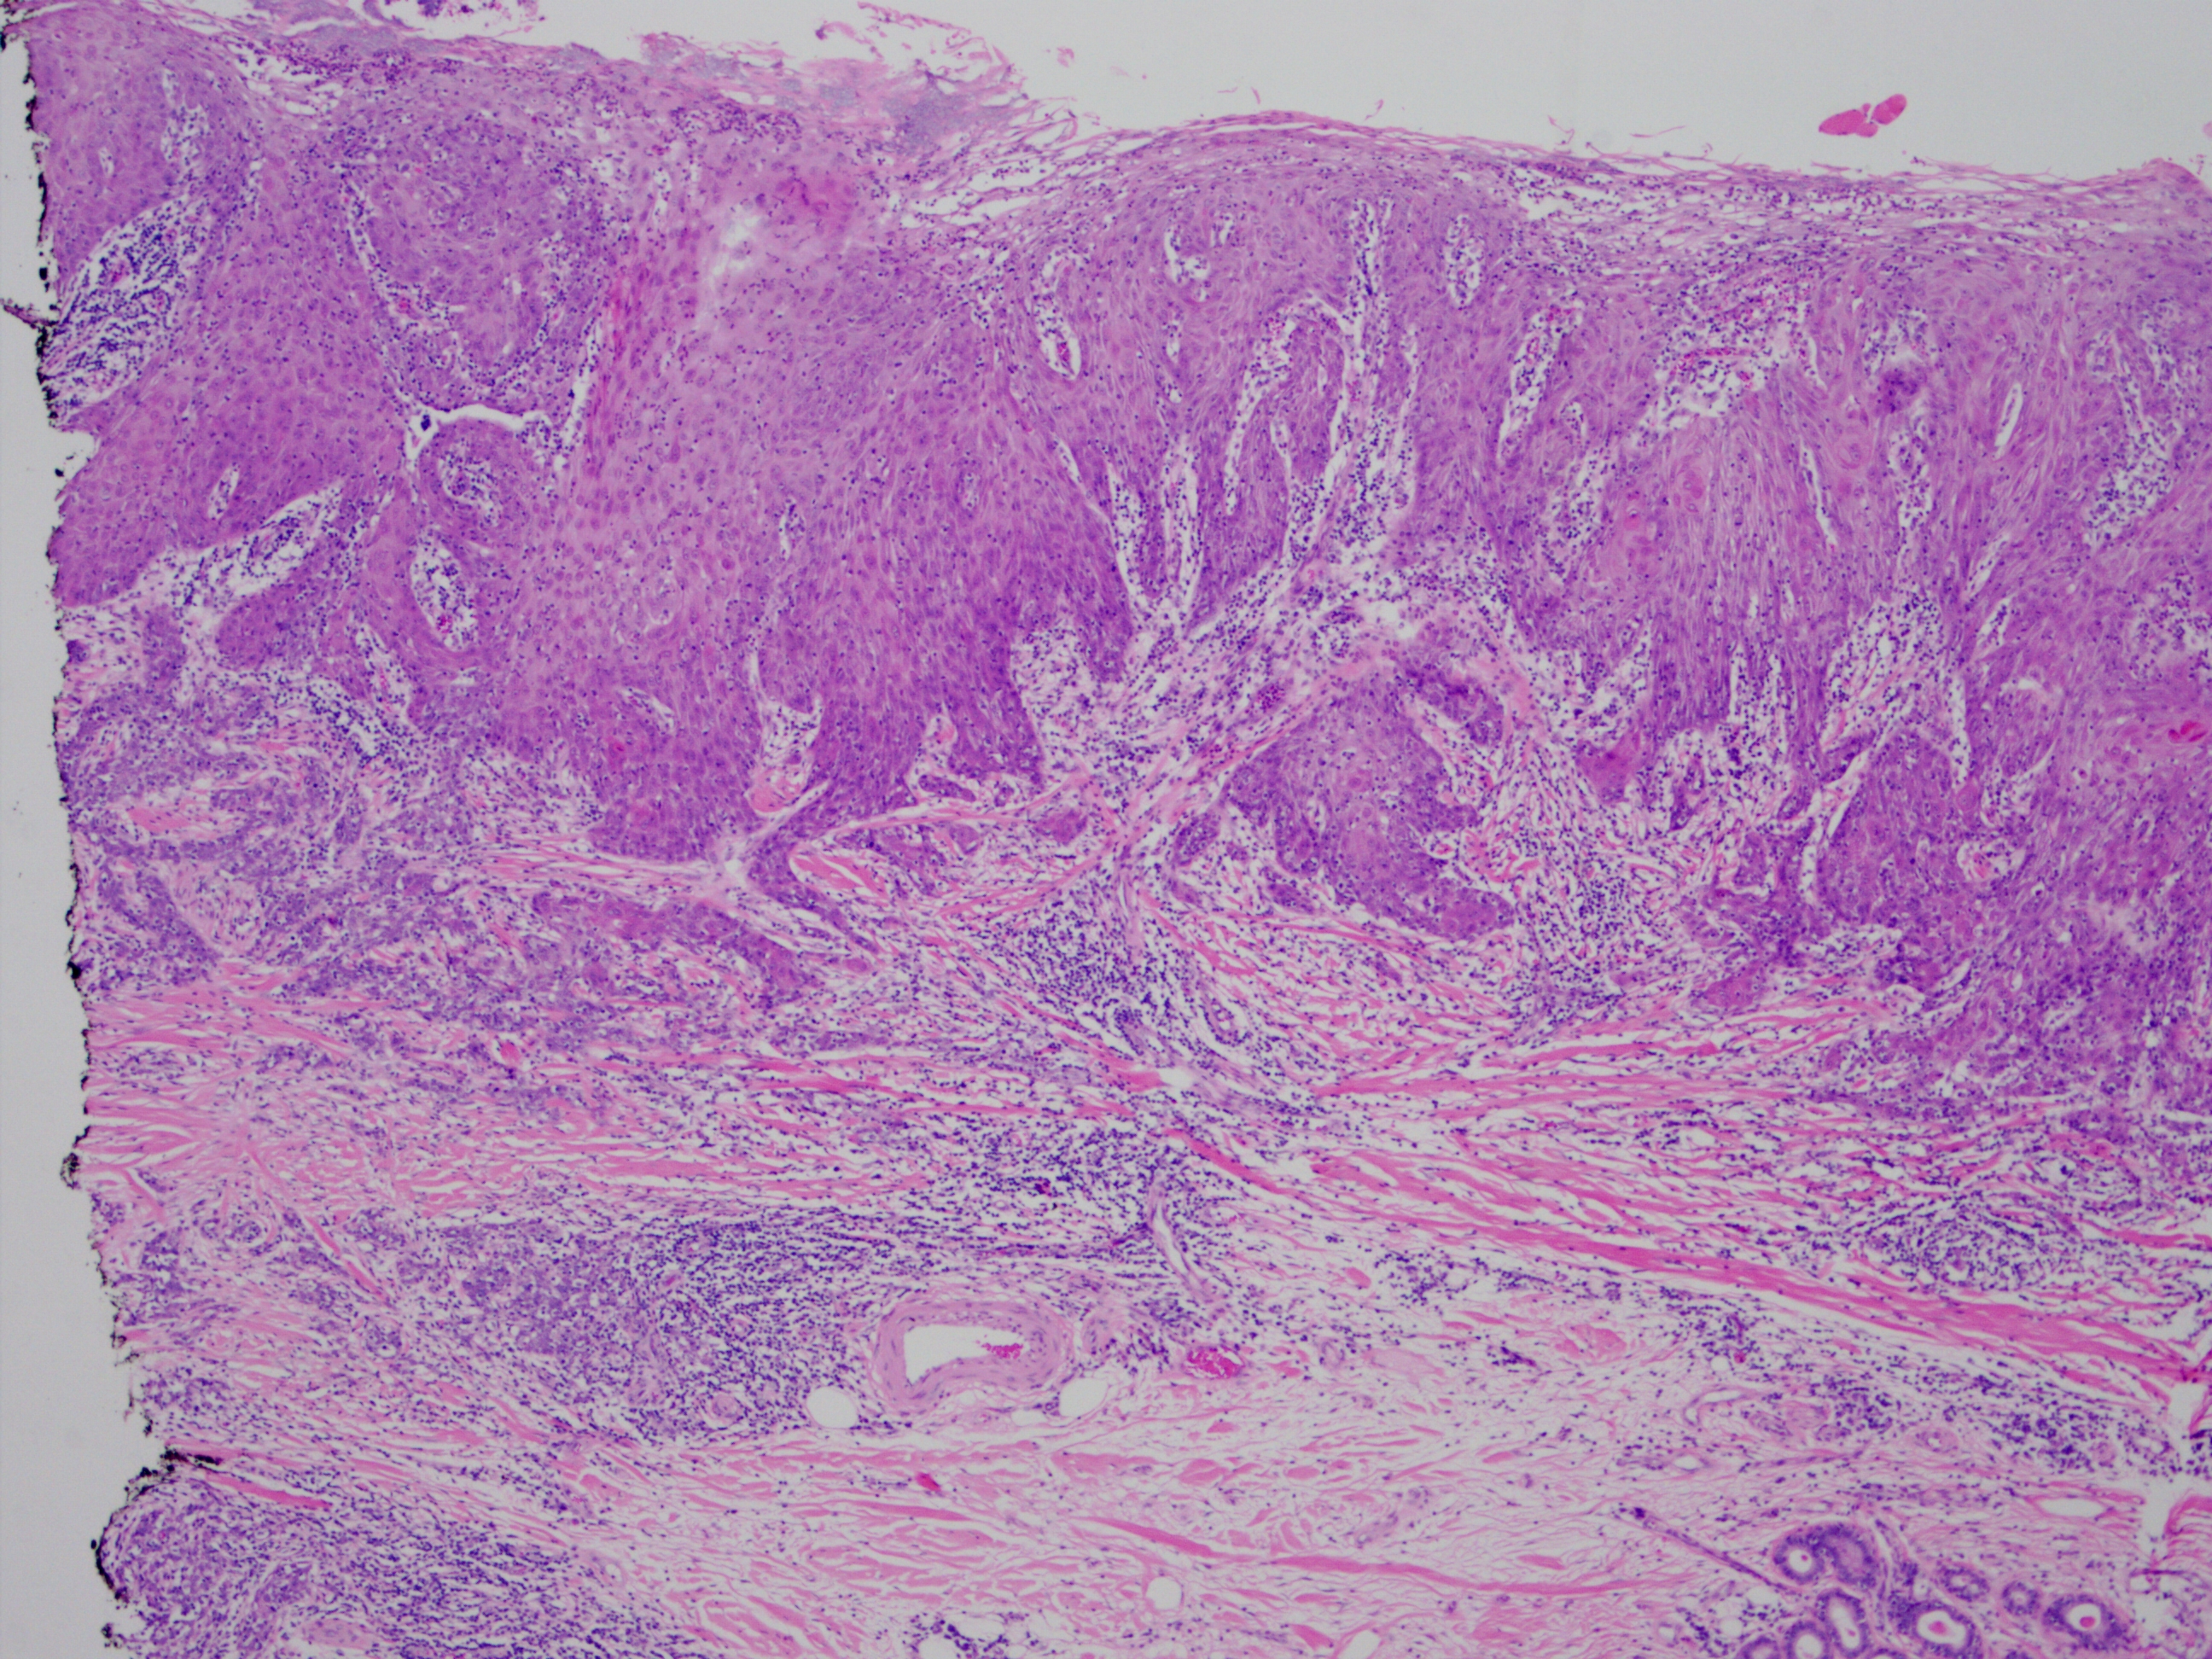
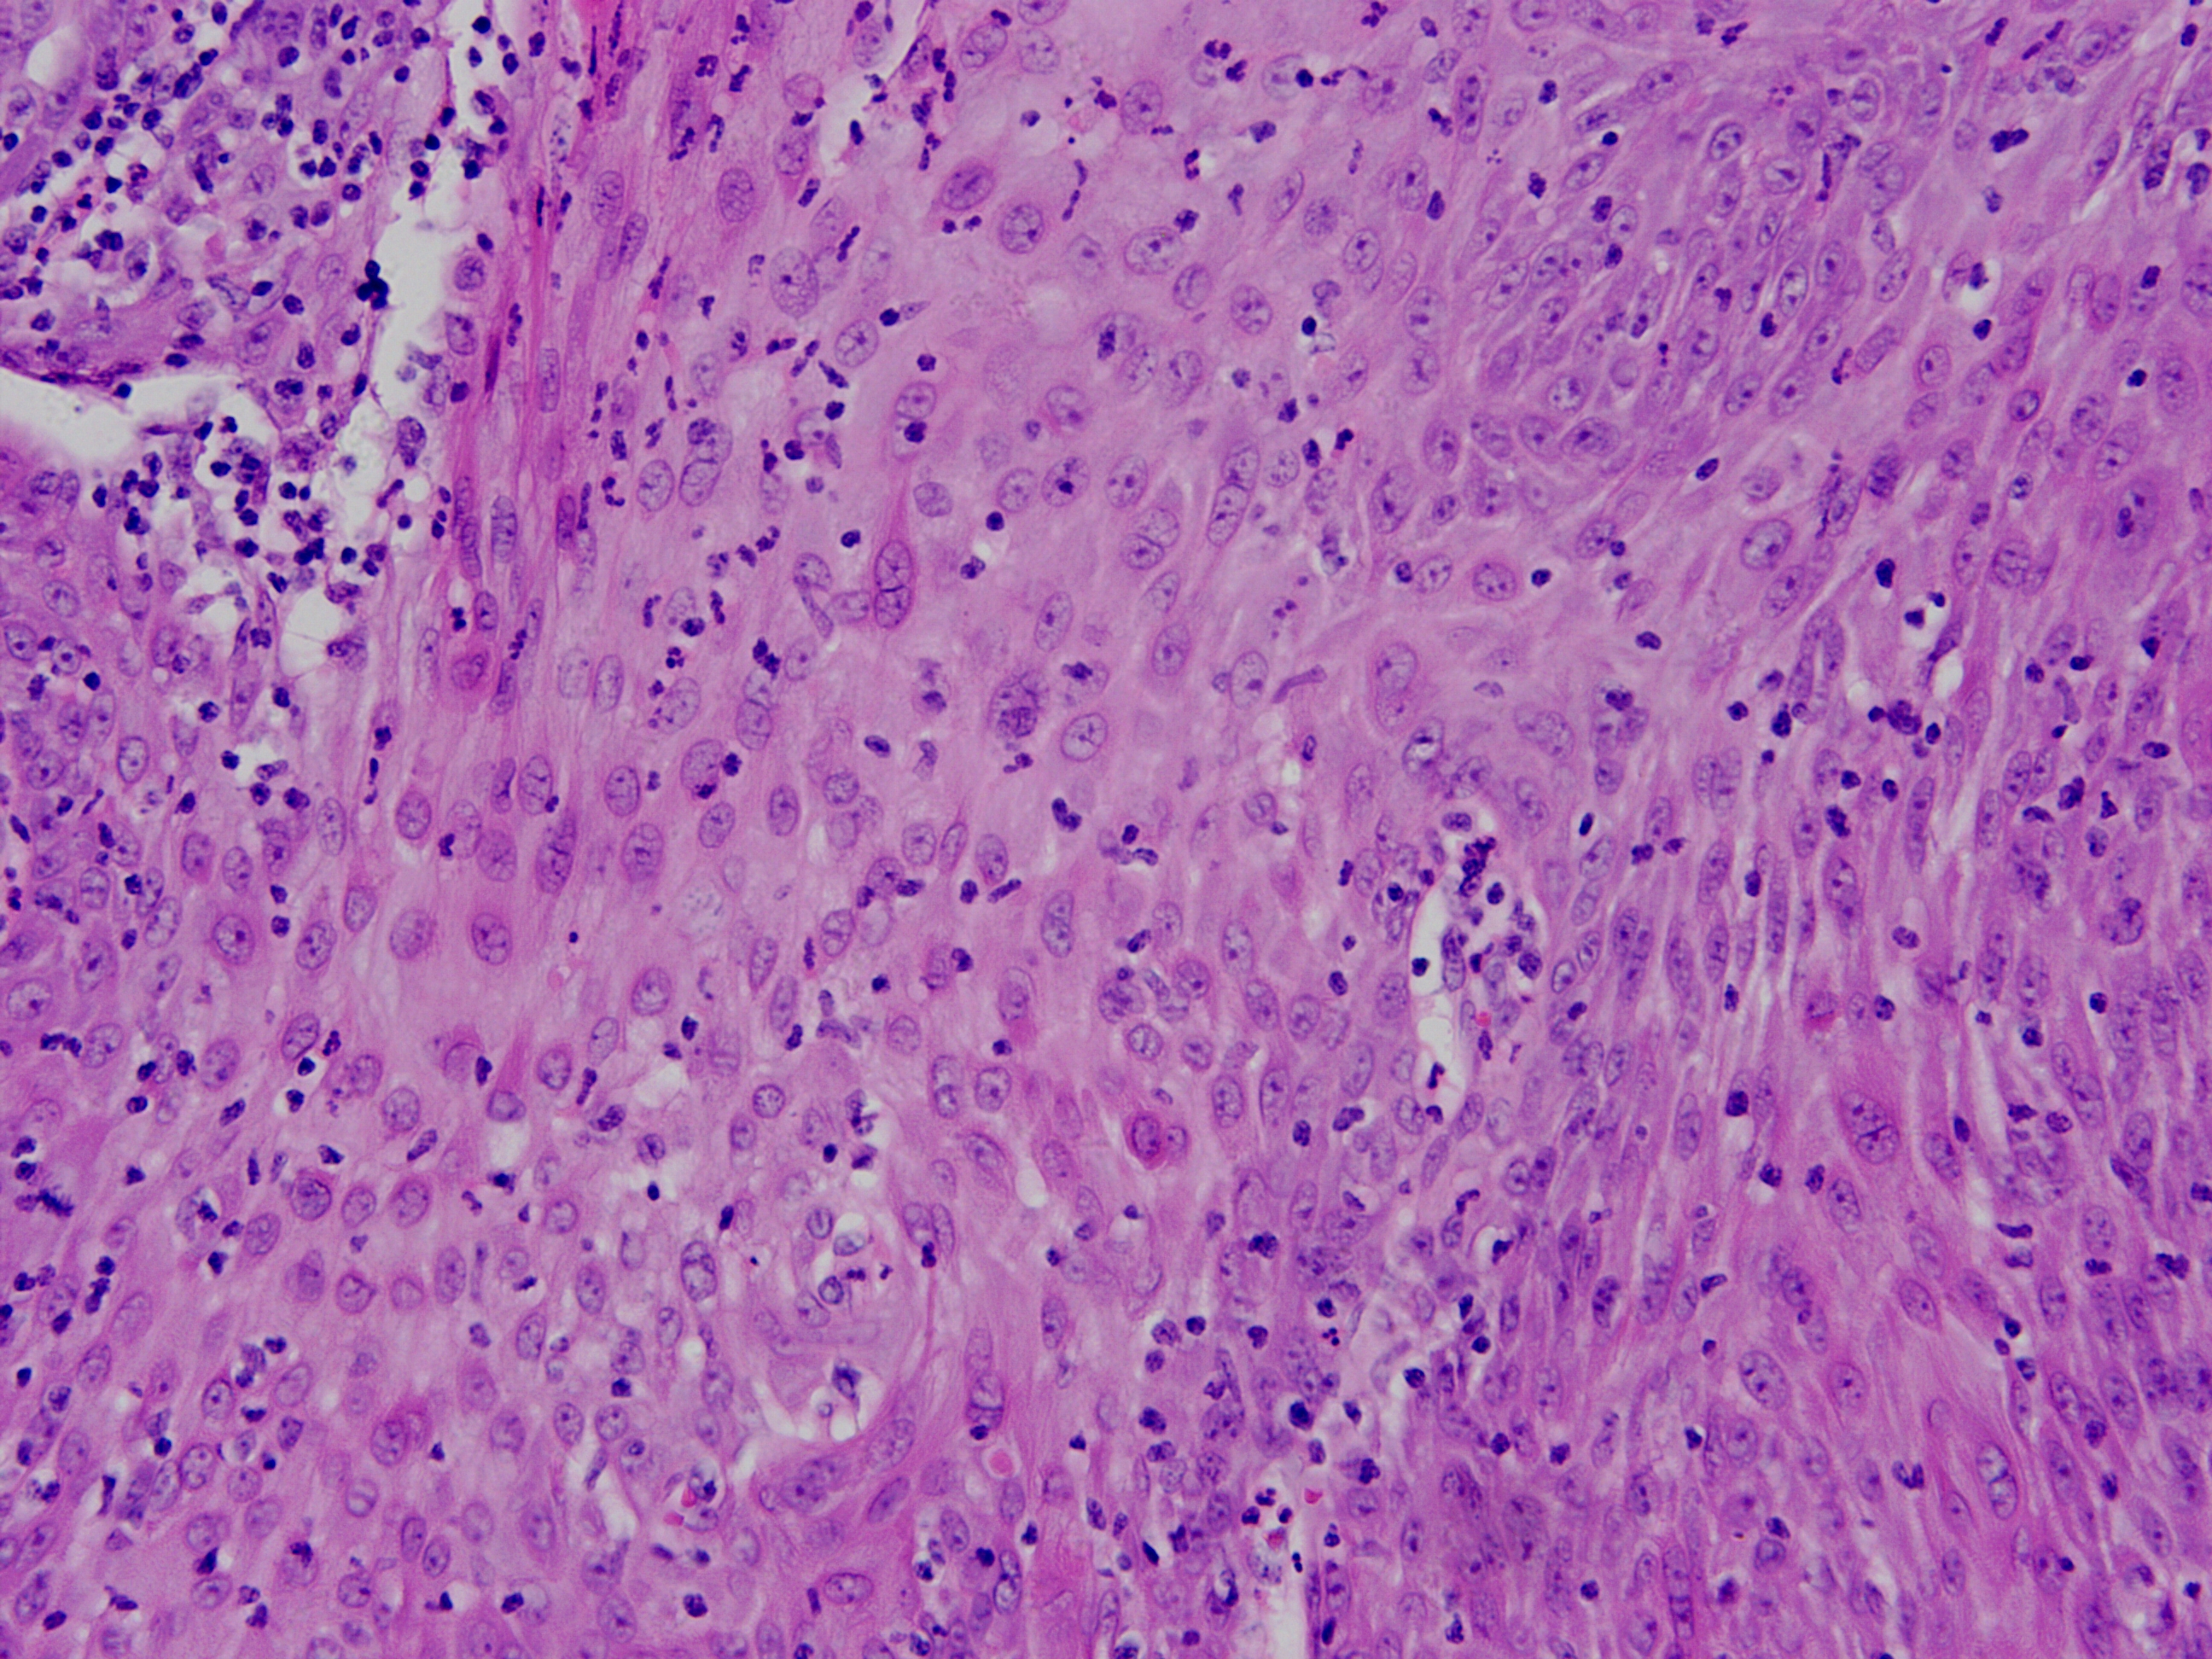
H&E-stained tissue from a patient who had surgery for a lesion of the gingiva or jaw. The photos show the tumor core.
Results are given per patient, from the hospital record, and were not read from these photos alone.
The diagnosis is oral squamous cell carcinoma, poorly differentiated. The record also documents lymph node metastasis. No evidence of perineural invasion or vascular invasion is recorded. The resection margin was clear of tumor.